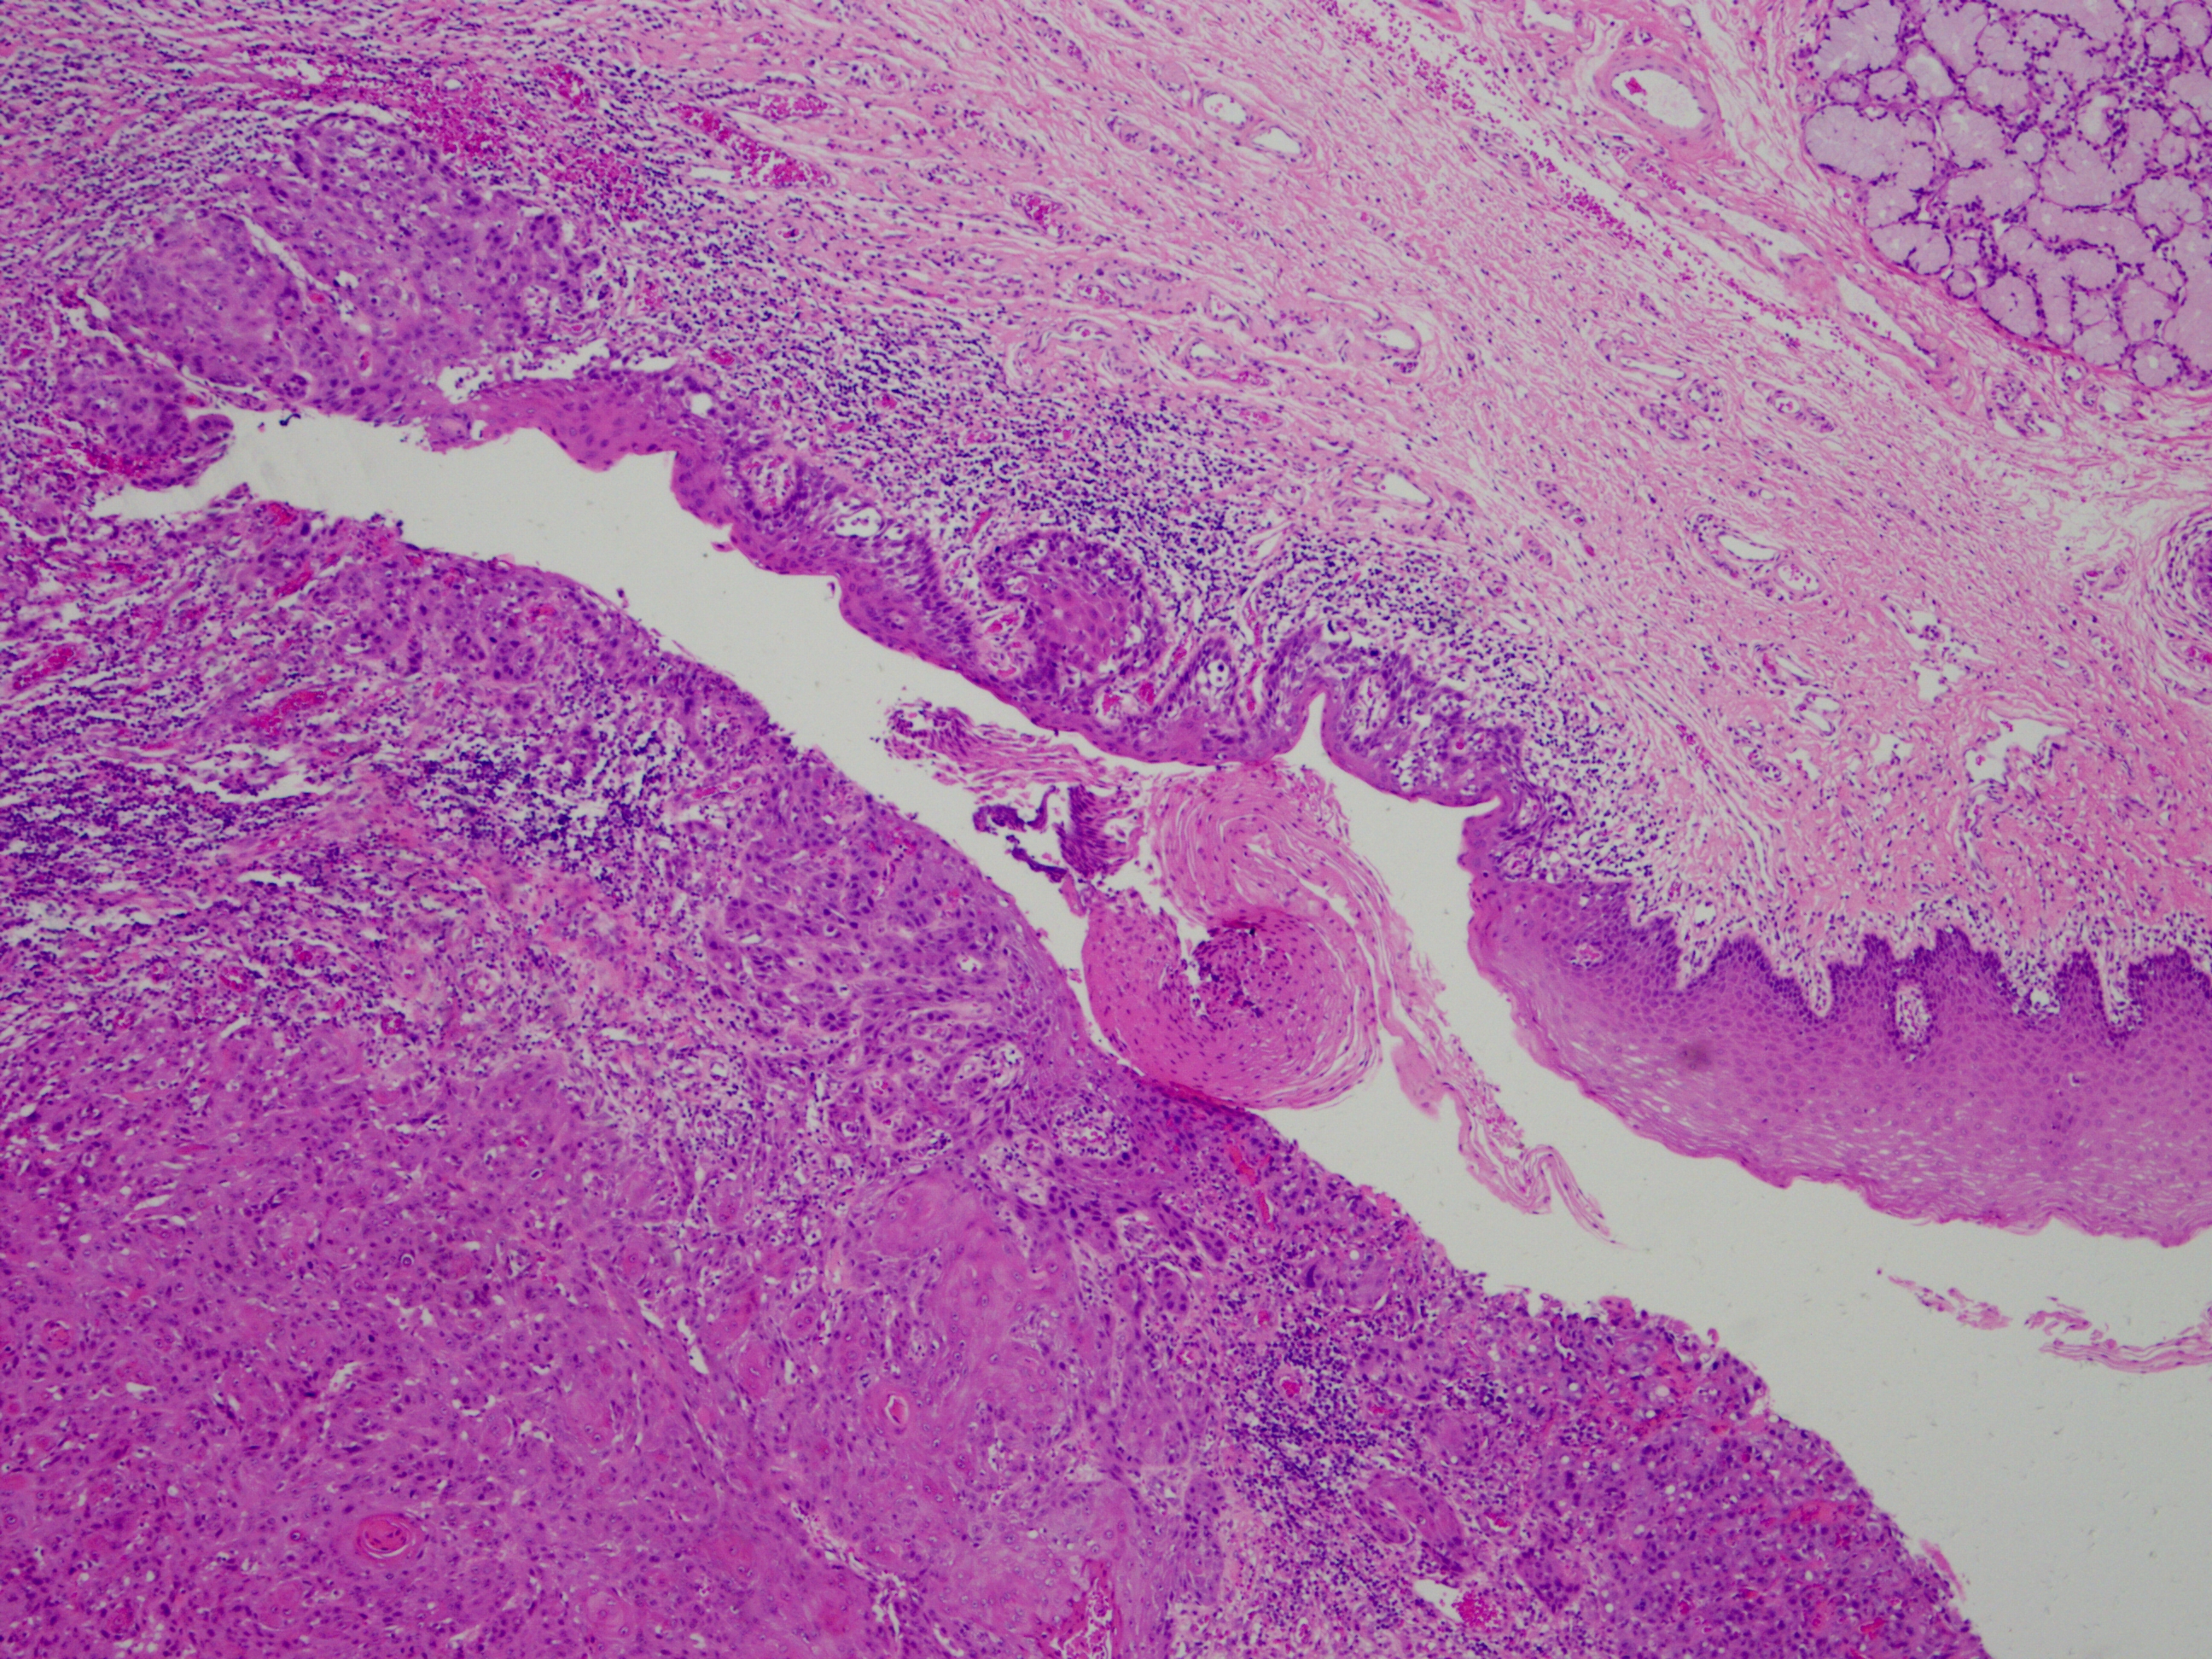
Image 1: H&E stain, original magnification x40.
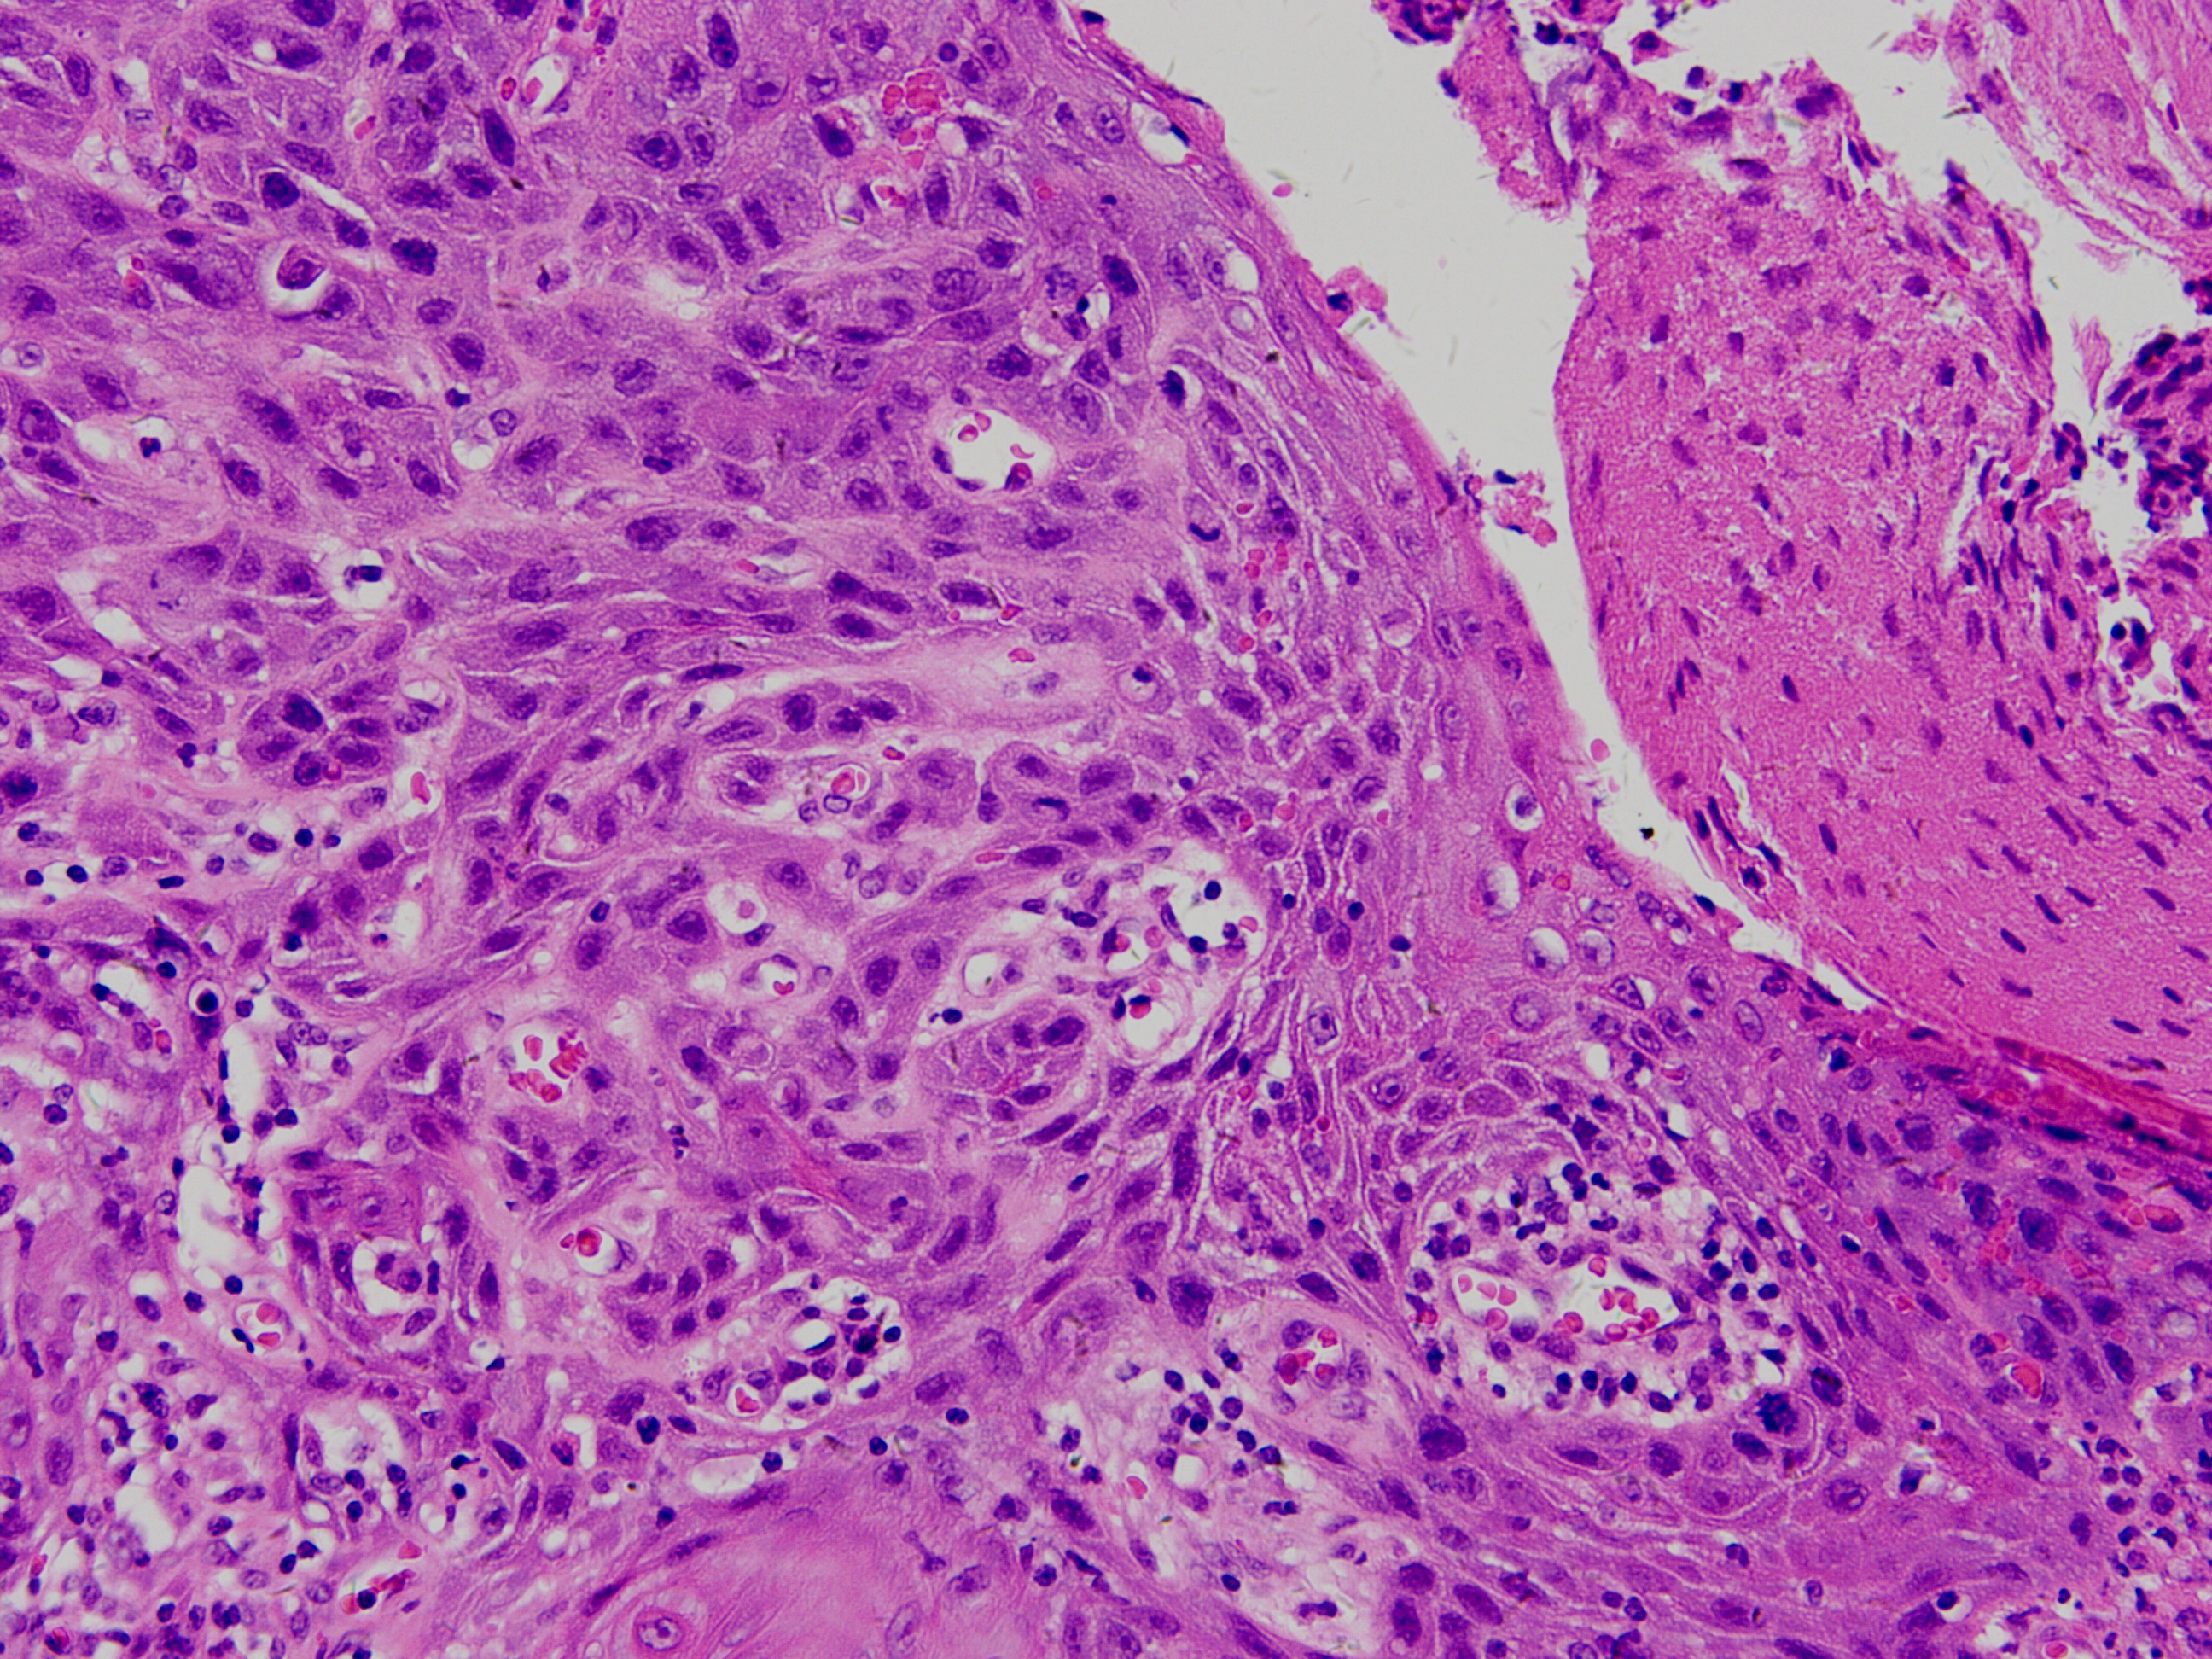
Image 2: H&E stain, original magnification x200.
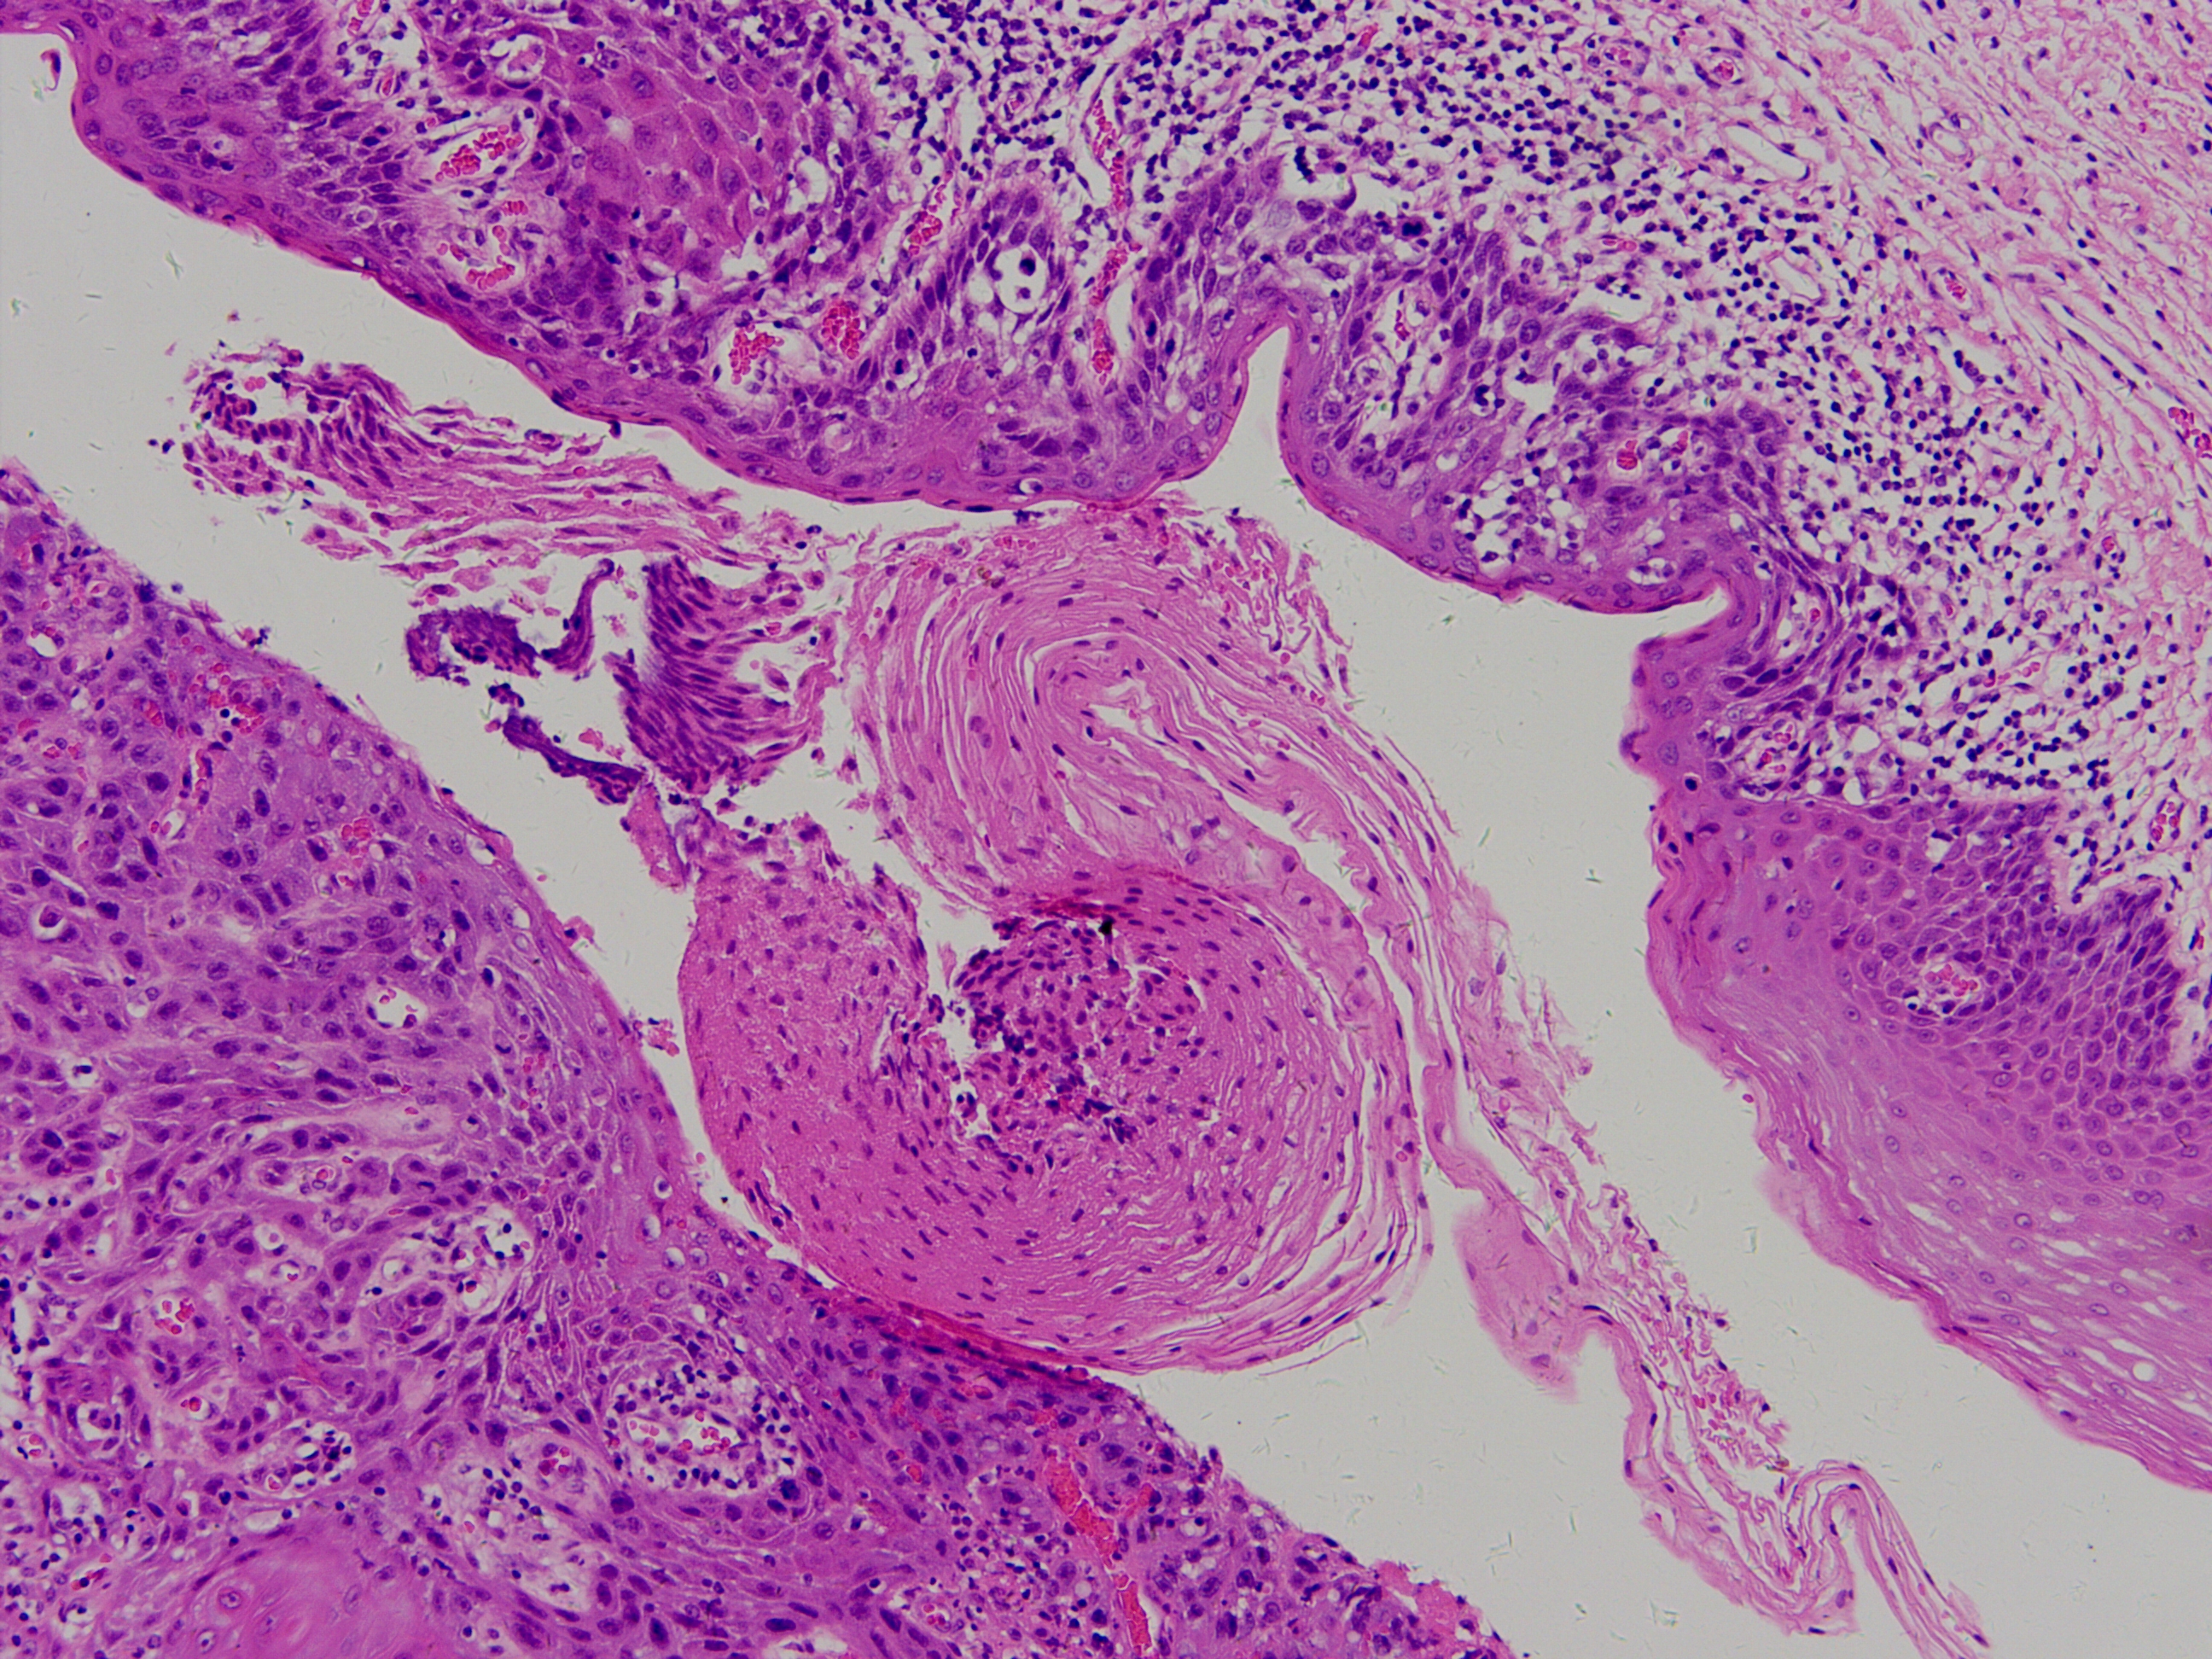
Image 3: H&E stain, original magnification x100.
Formalin-fixed, paraffin-embedded tissue from the tongue, stained with H&E; three views of one area from the lesion.
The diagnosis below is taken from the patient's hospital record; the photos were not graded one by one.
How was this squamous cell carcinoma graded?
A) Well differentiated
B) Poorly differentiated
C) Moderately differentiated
Moderately differentiated (option C).